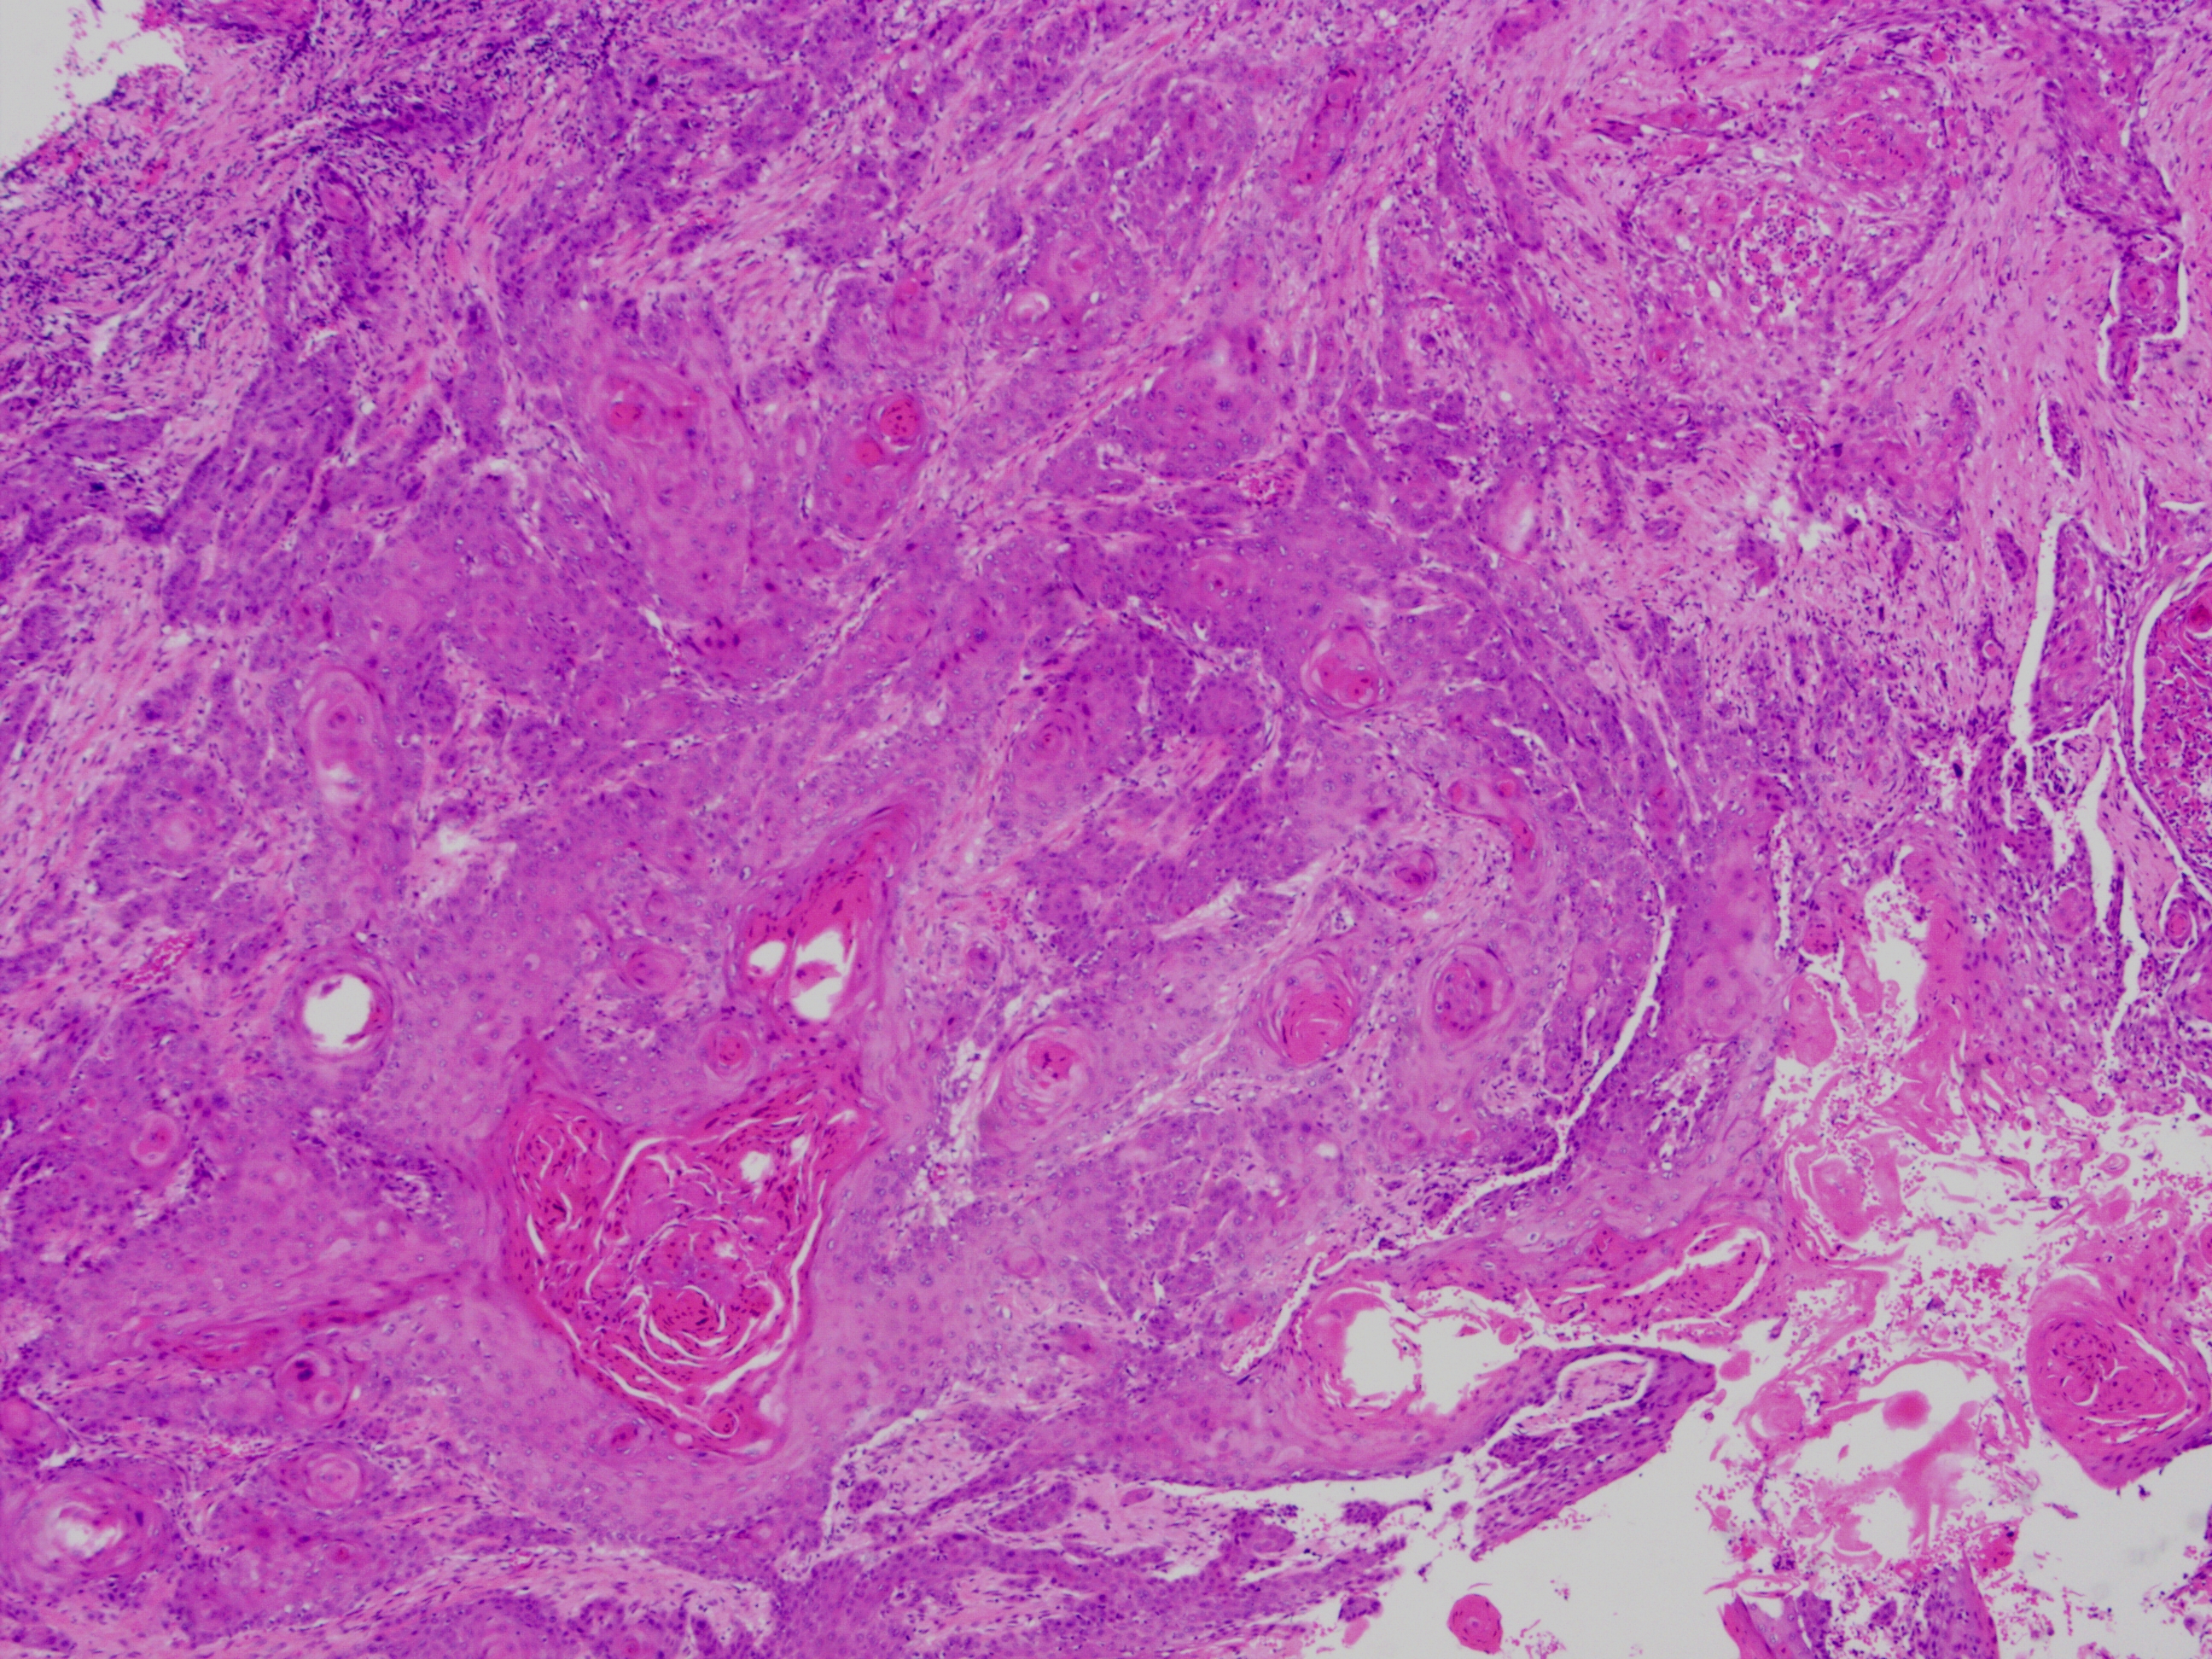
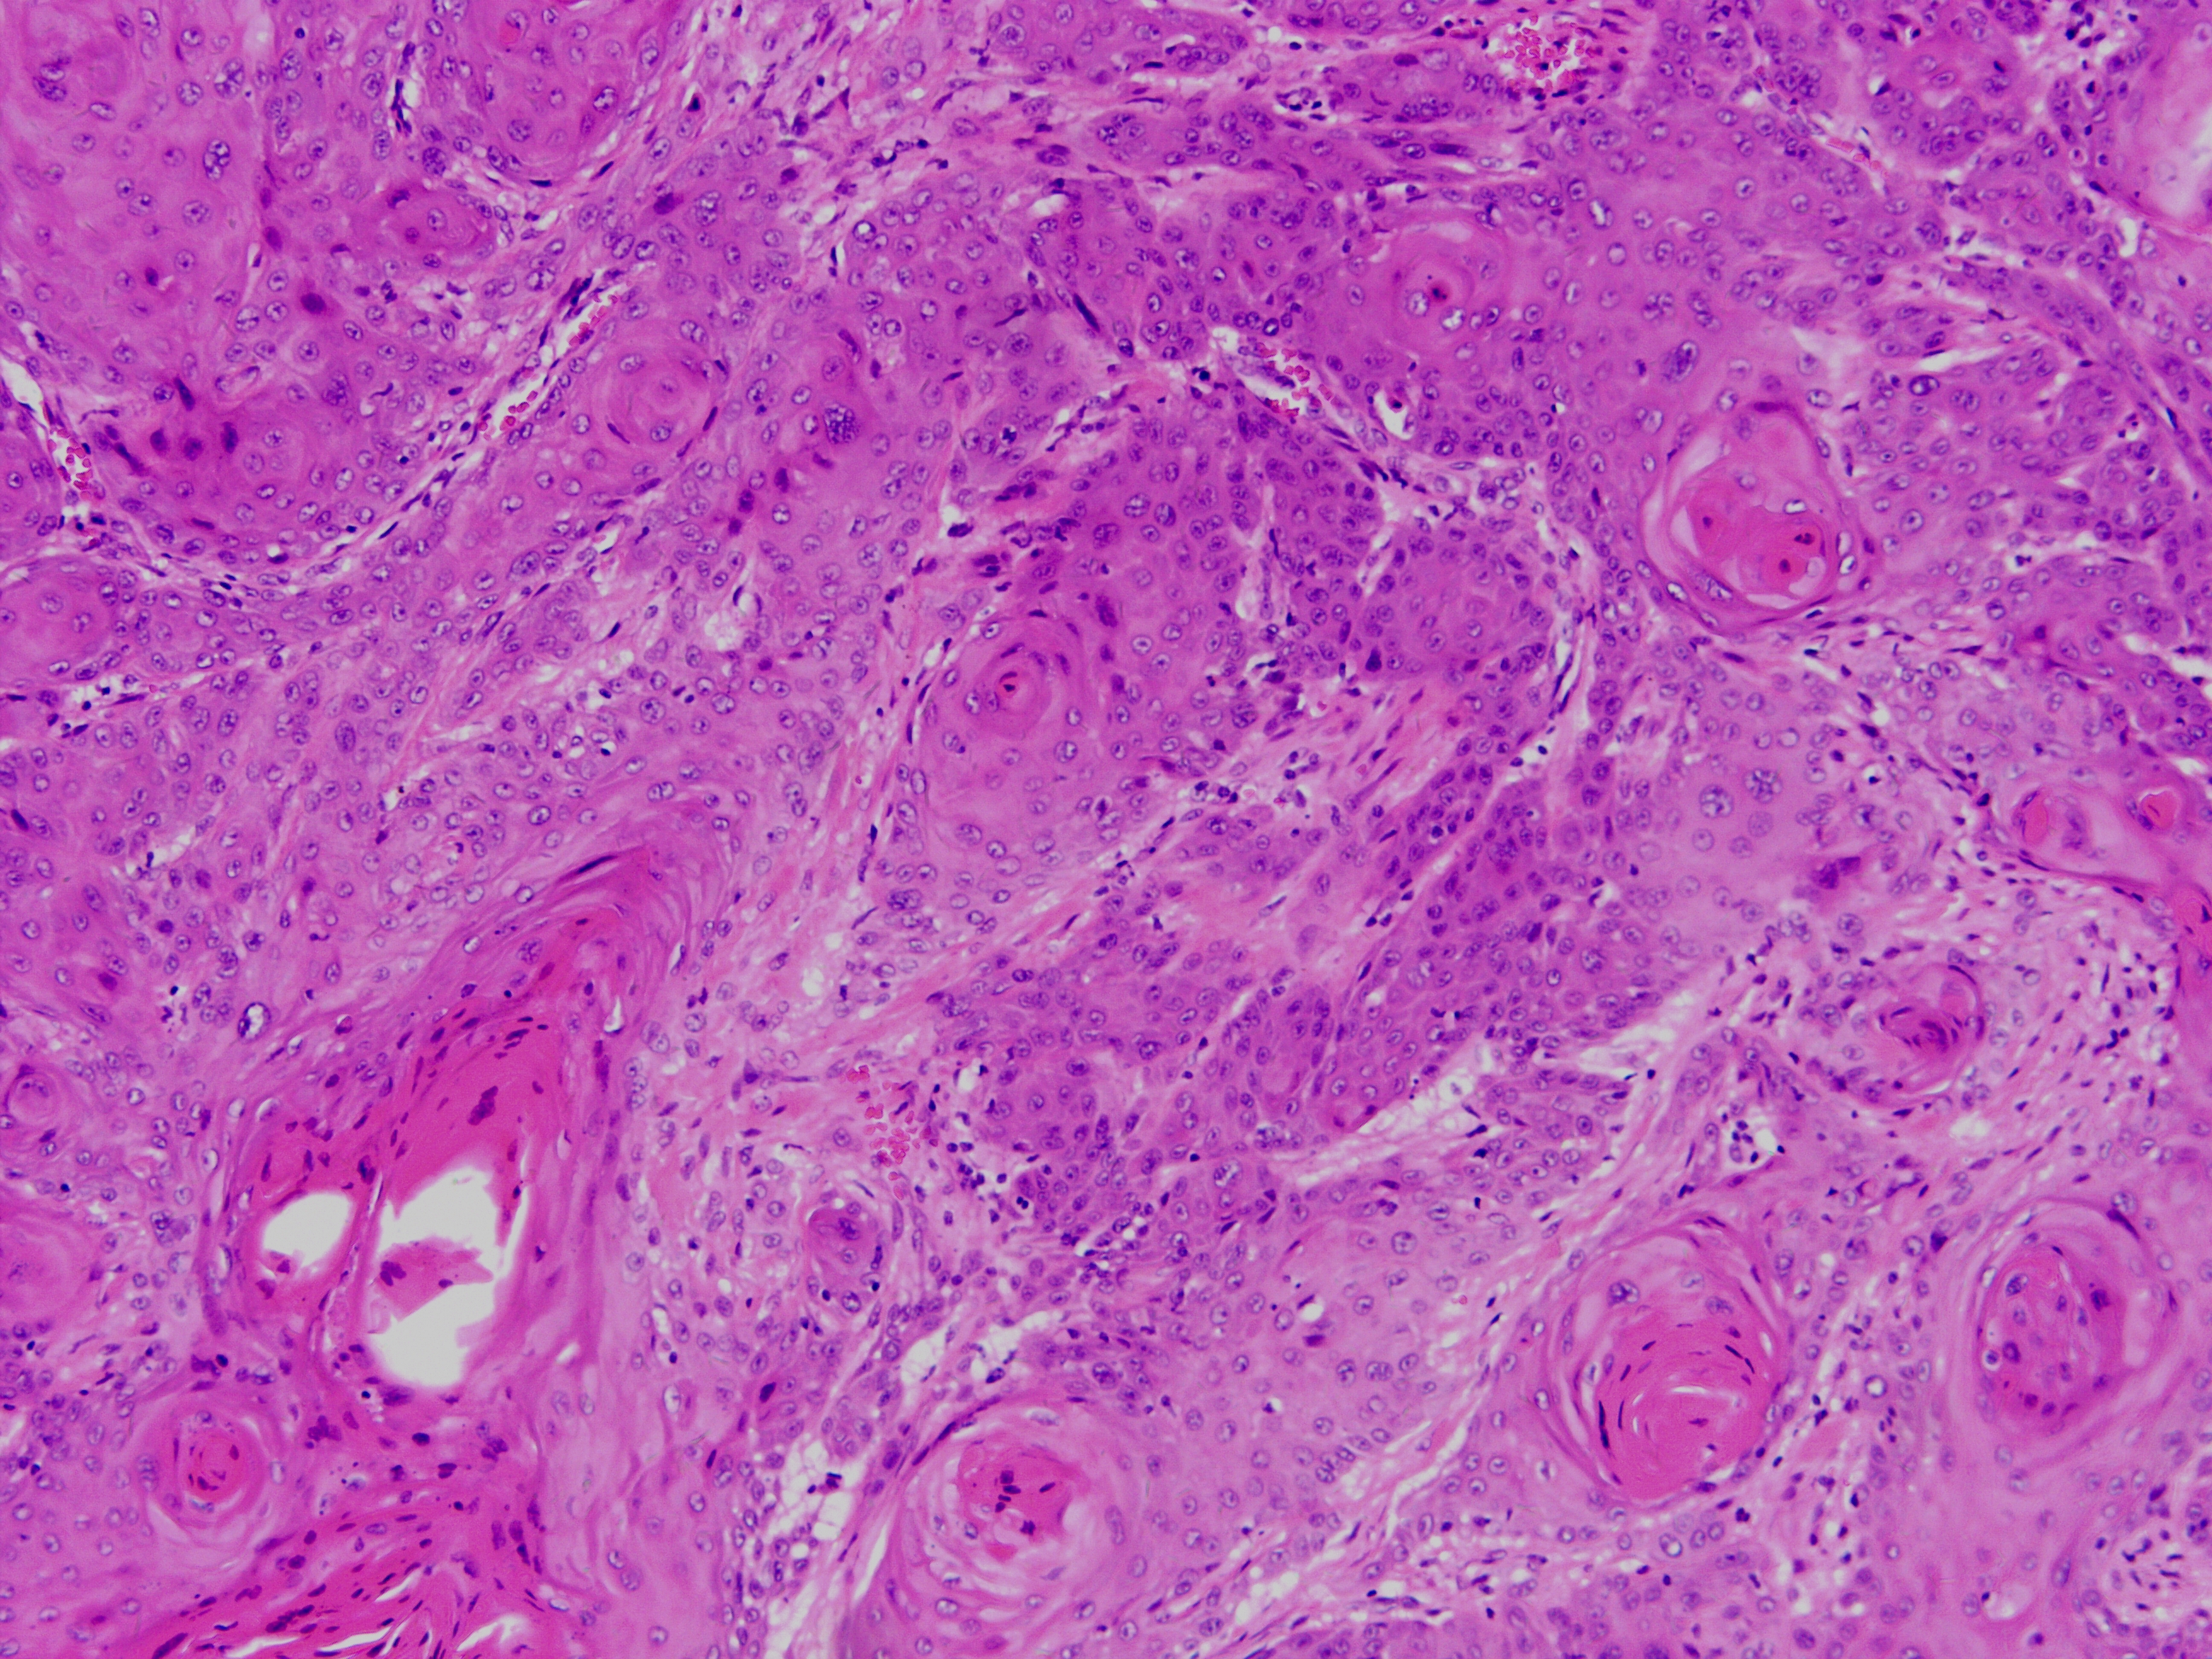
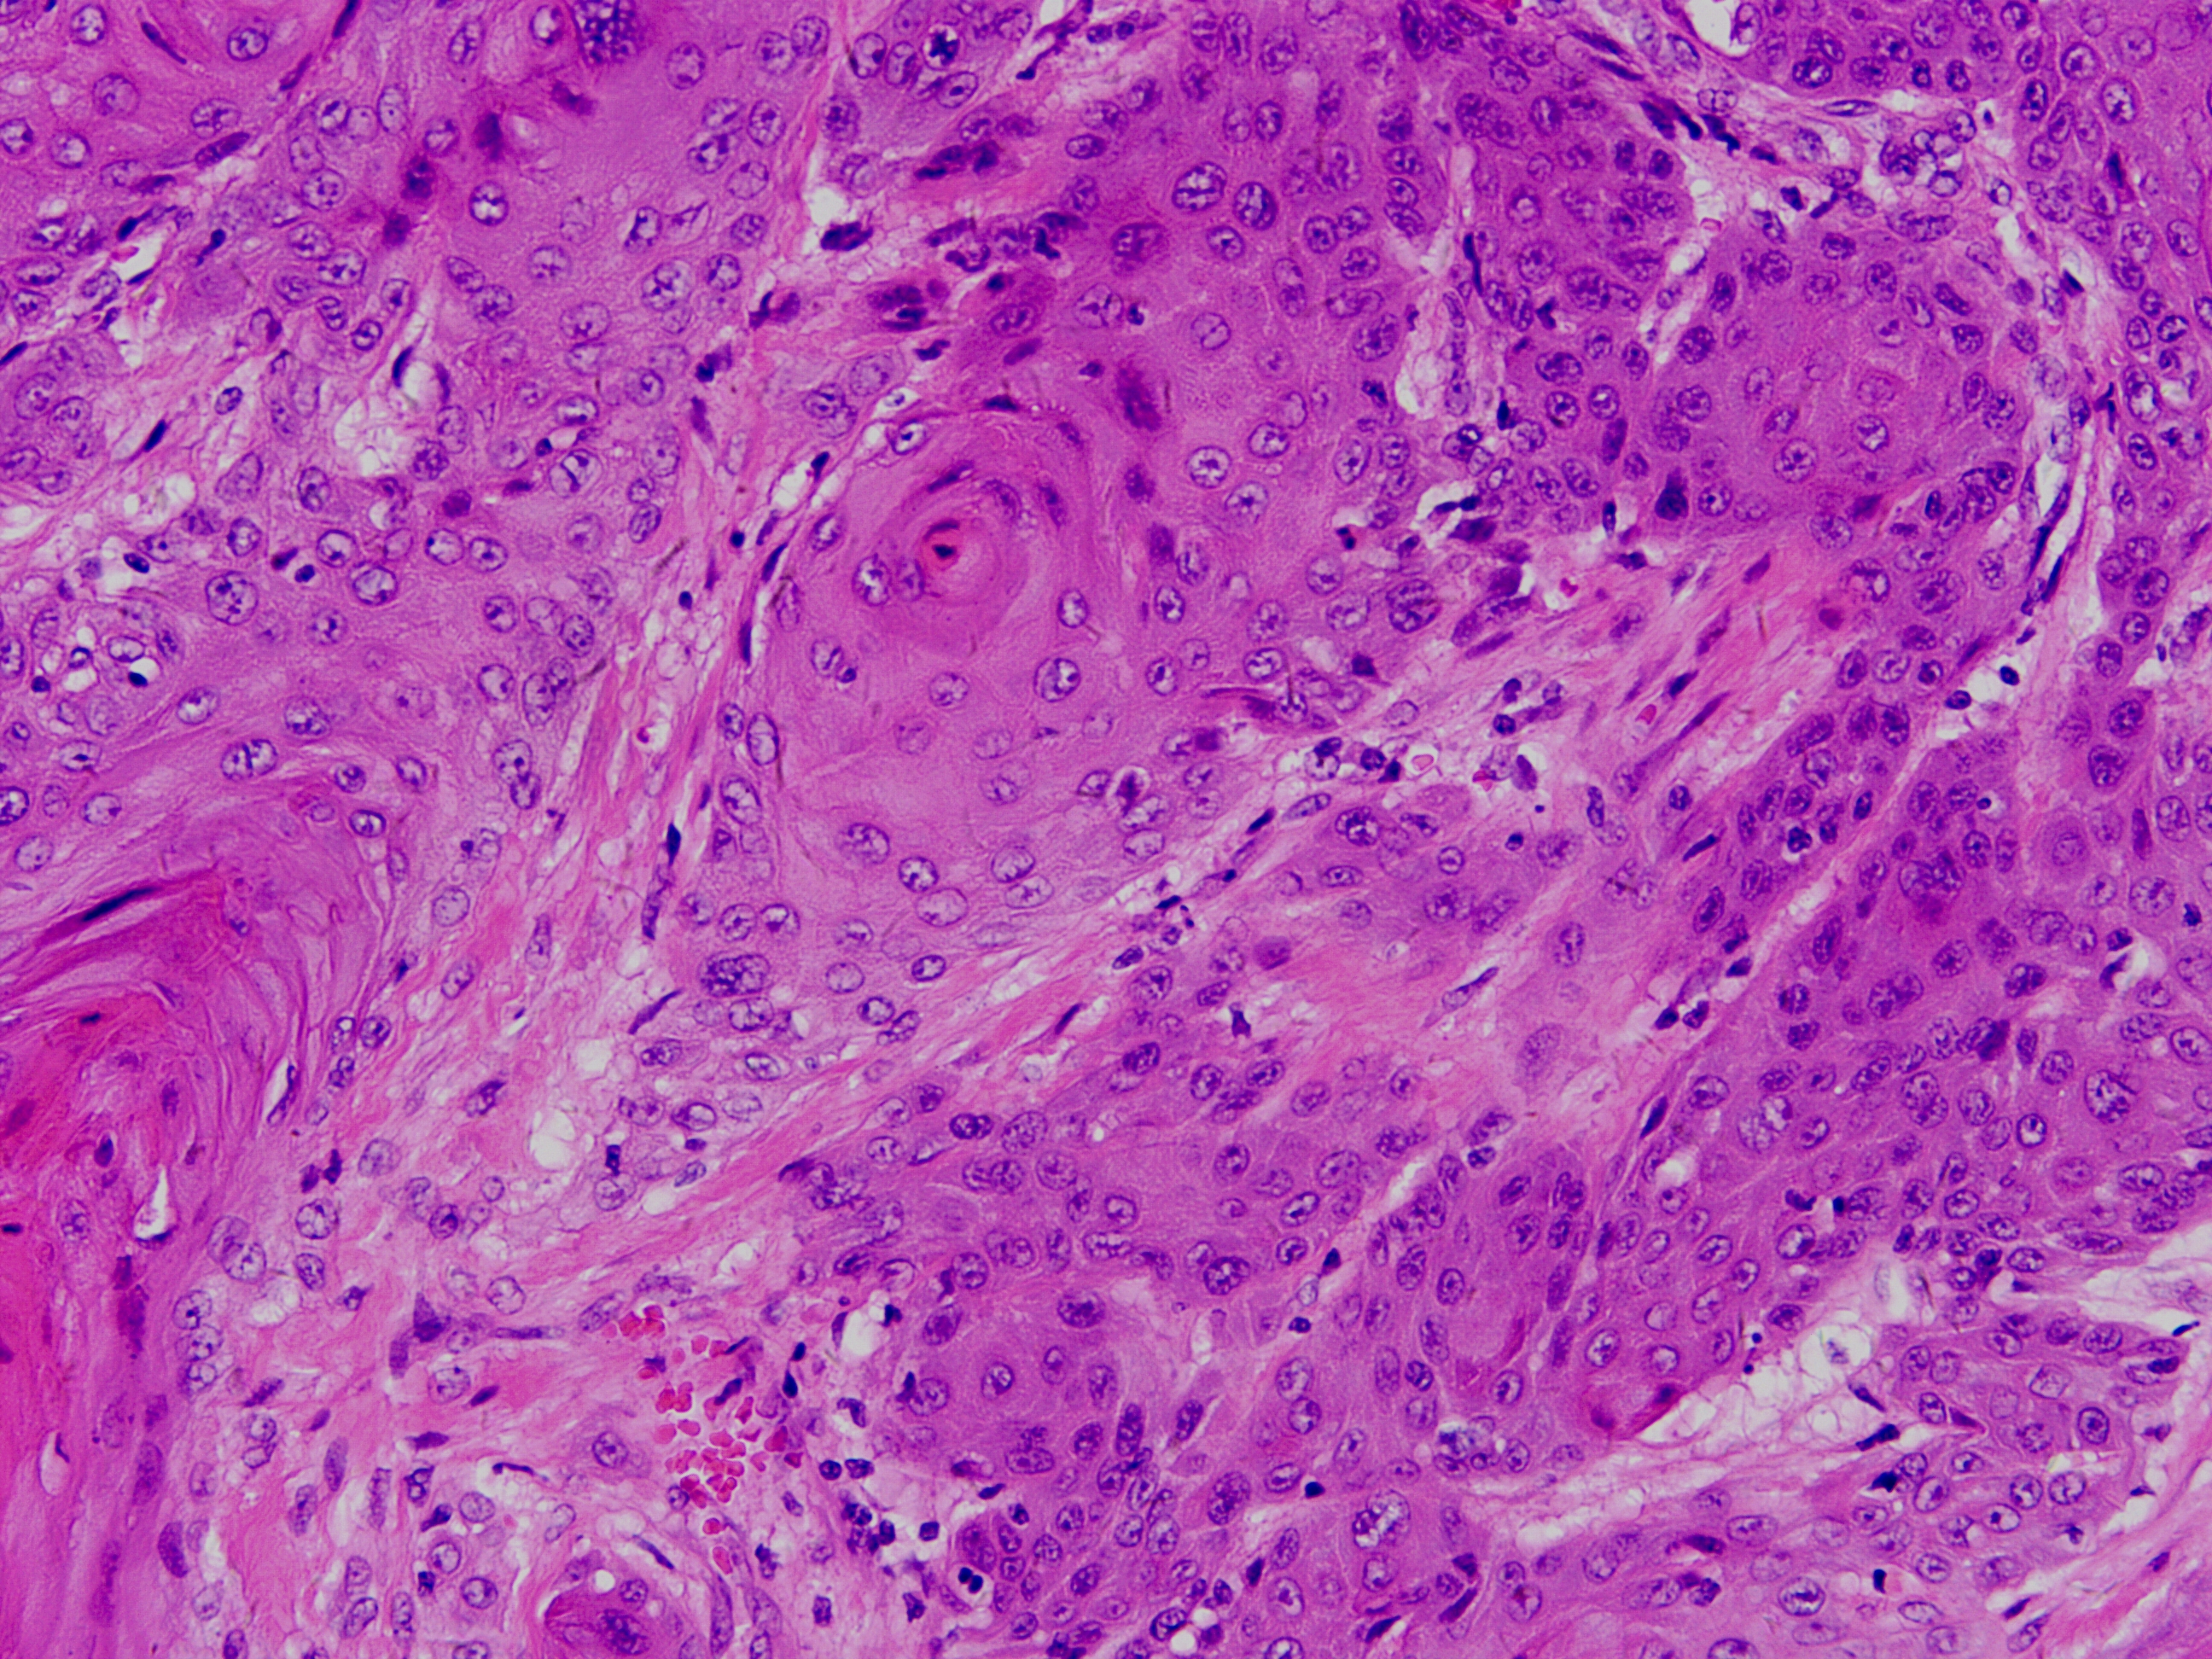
Paraffin section from the gingiva or jaw, H&E: three views of one area from the central part of the tumor at original magnifications of x40, x100 and x200, in that order.
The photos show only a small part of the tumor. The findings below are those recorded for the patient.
{
  "diagnosis": "oral squamous cell carcinoma",
  "differentiation": "well differentiated",
  "recorded_in_chart": {
    "perineural_invasion": false,
    "vascular_invasion": false,
    "surgical_margin": "clear of tumor"
  }
}